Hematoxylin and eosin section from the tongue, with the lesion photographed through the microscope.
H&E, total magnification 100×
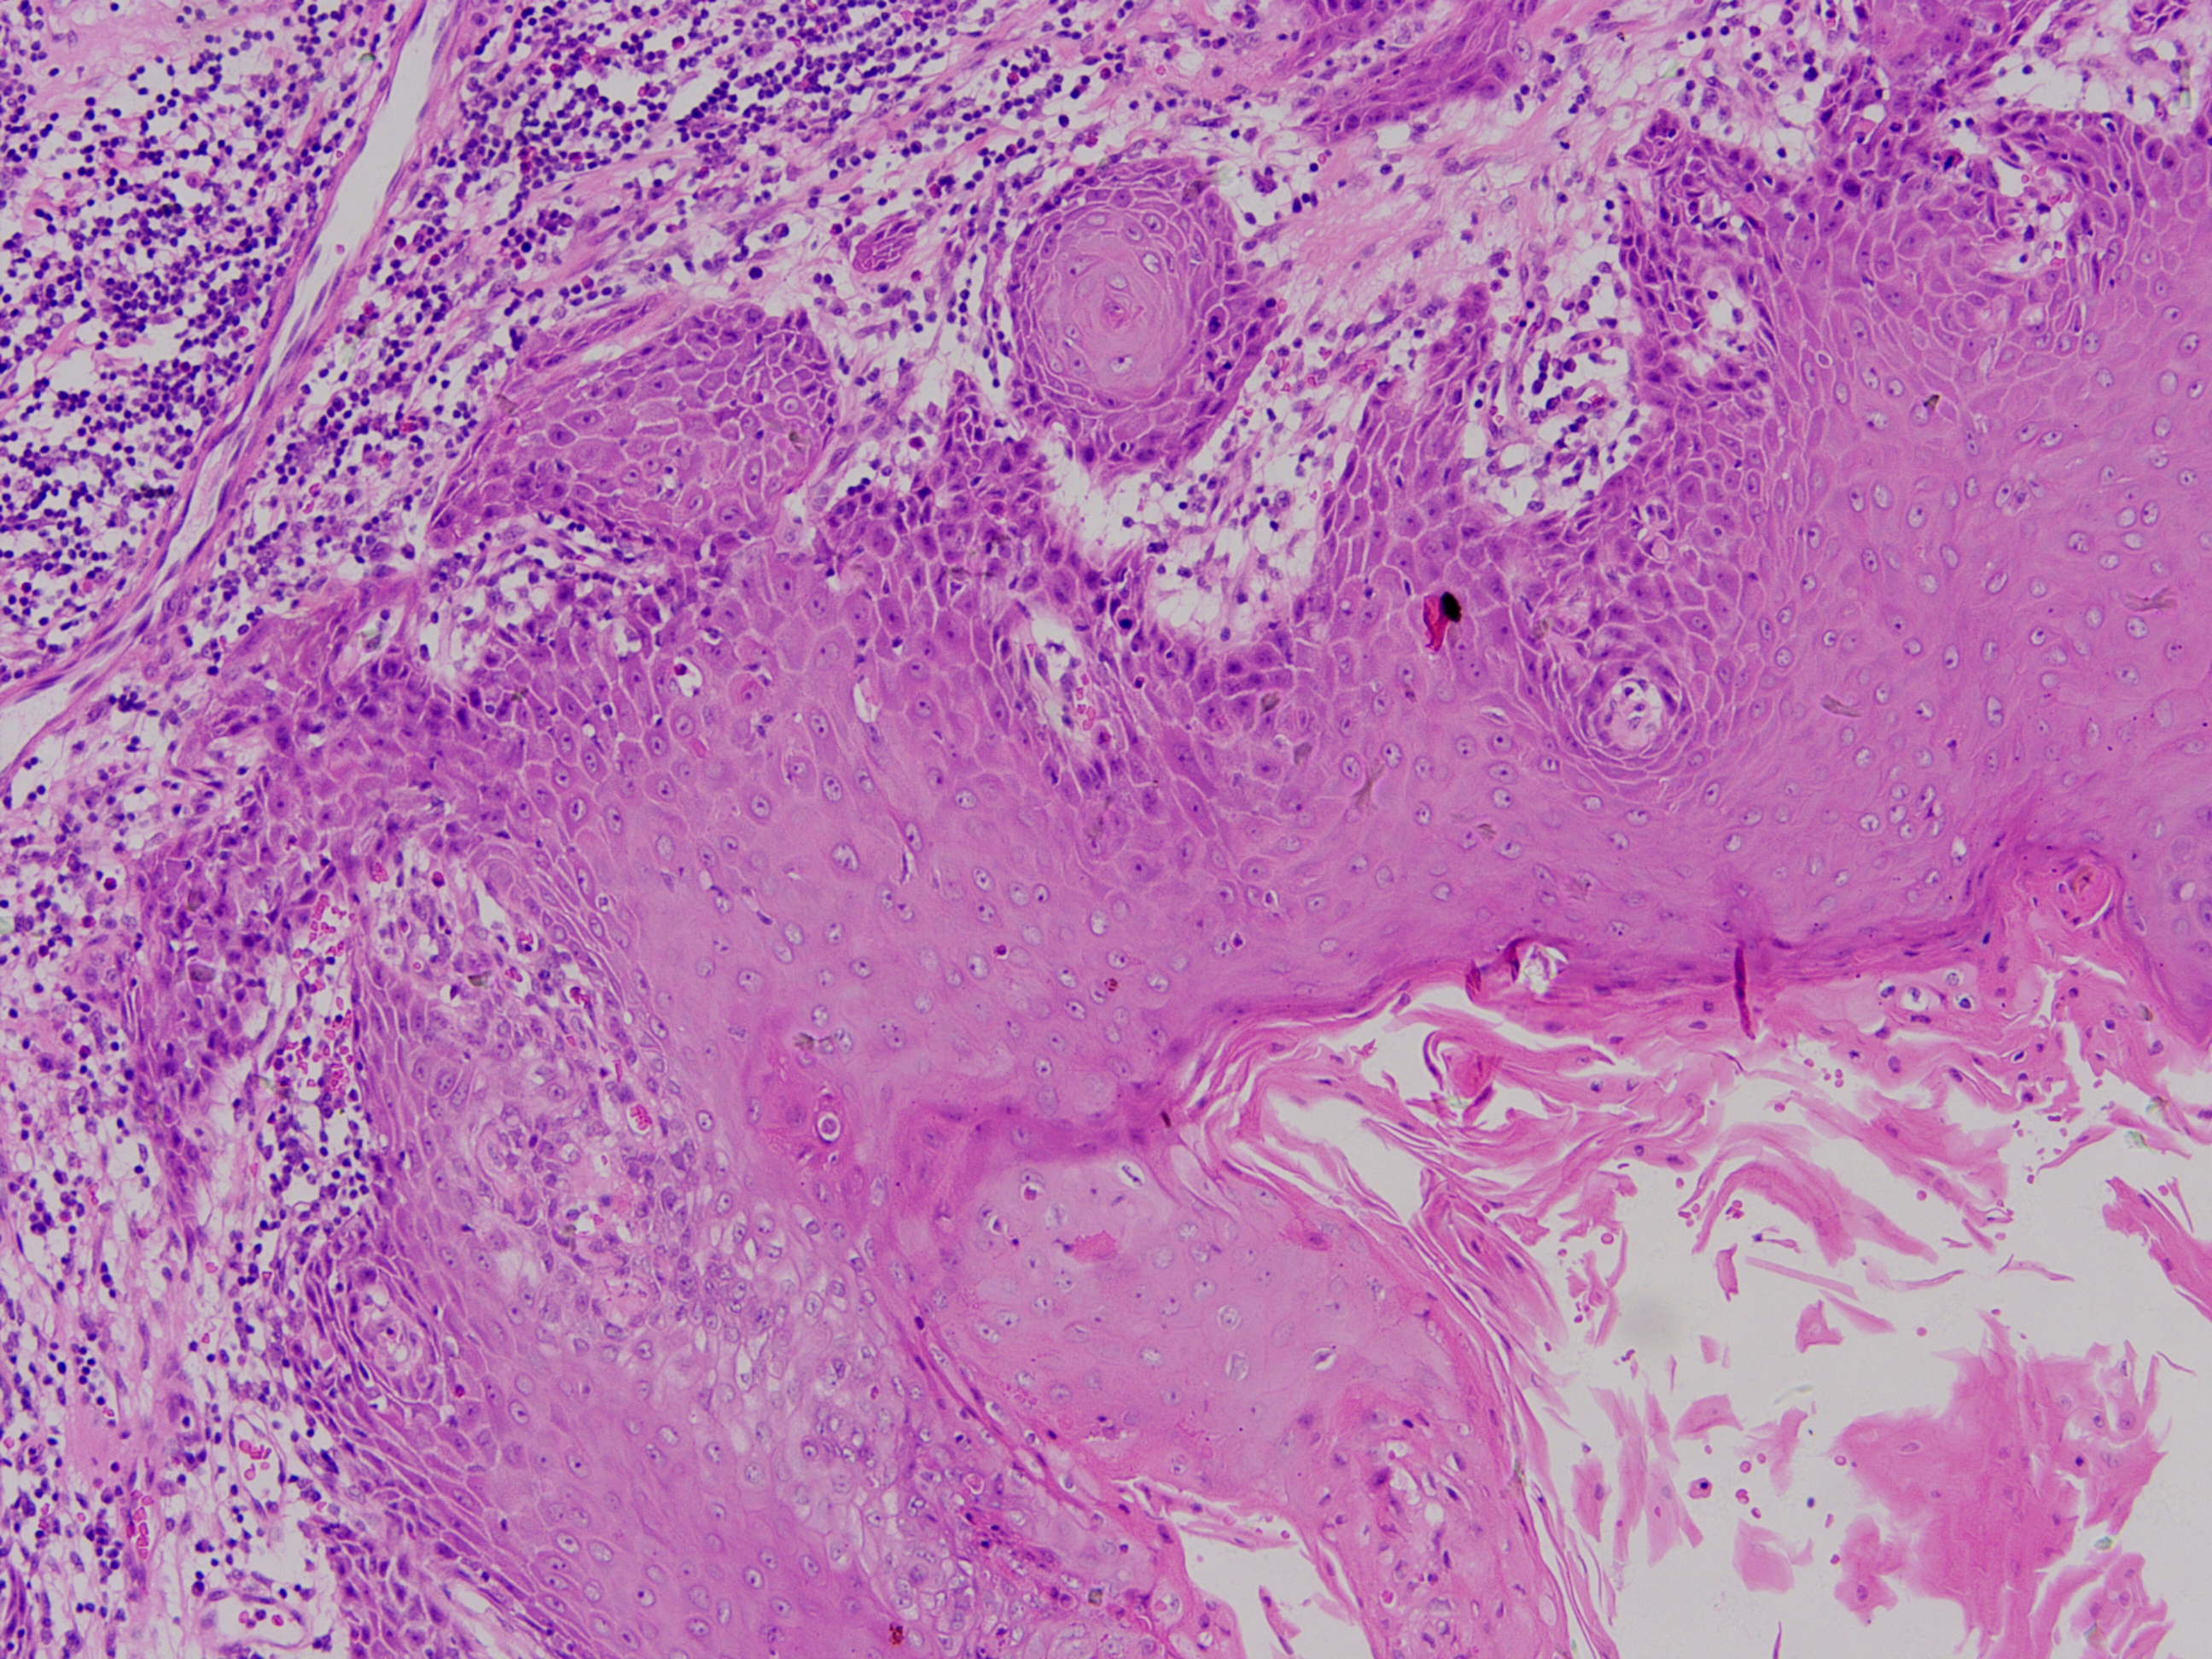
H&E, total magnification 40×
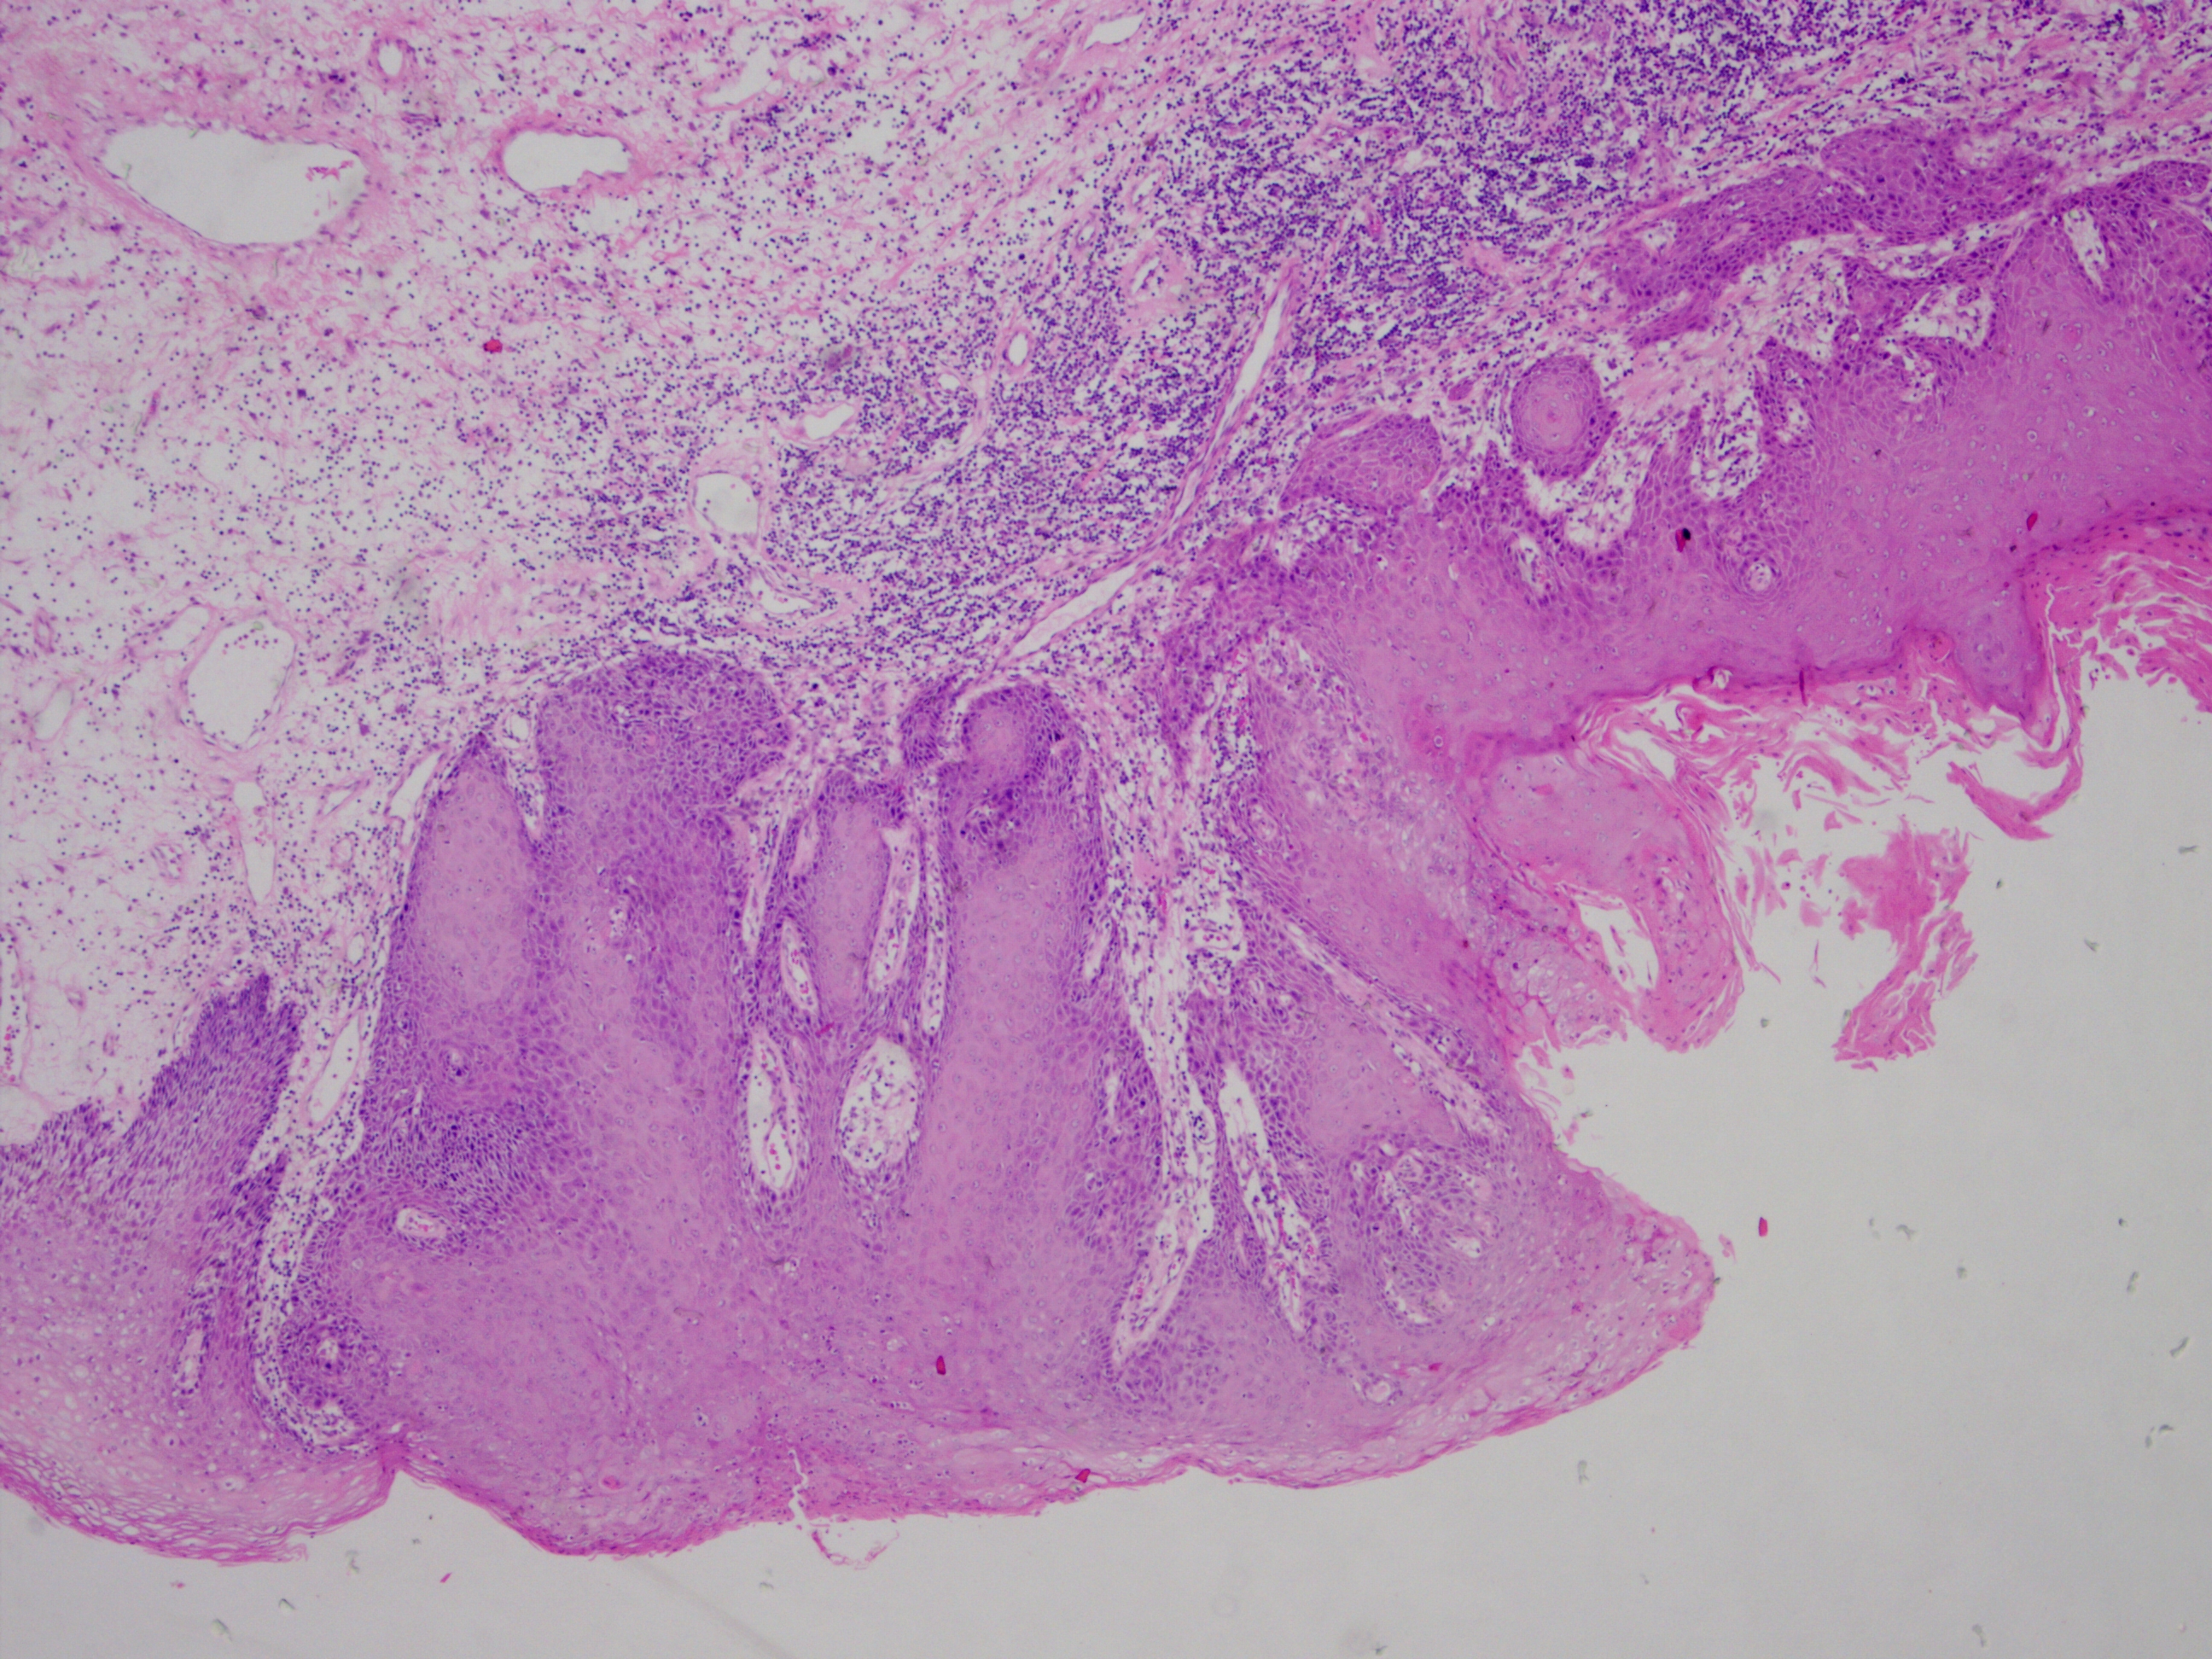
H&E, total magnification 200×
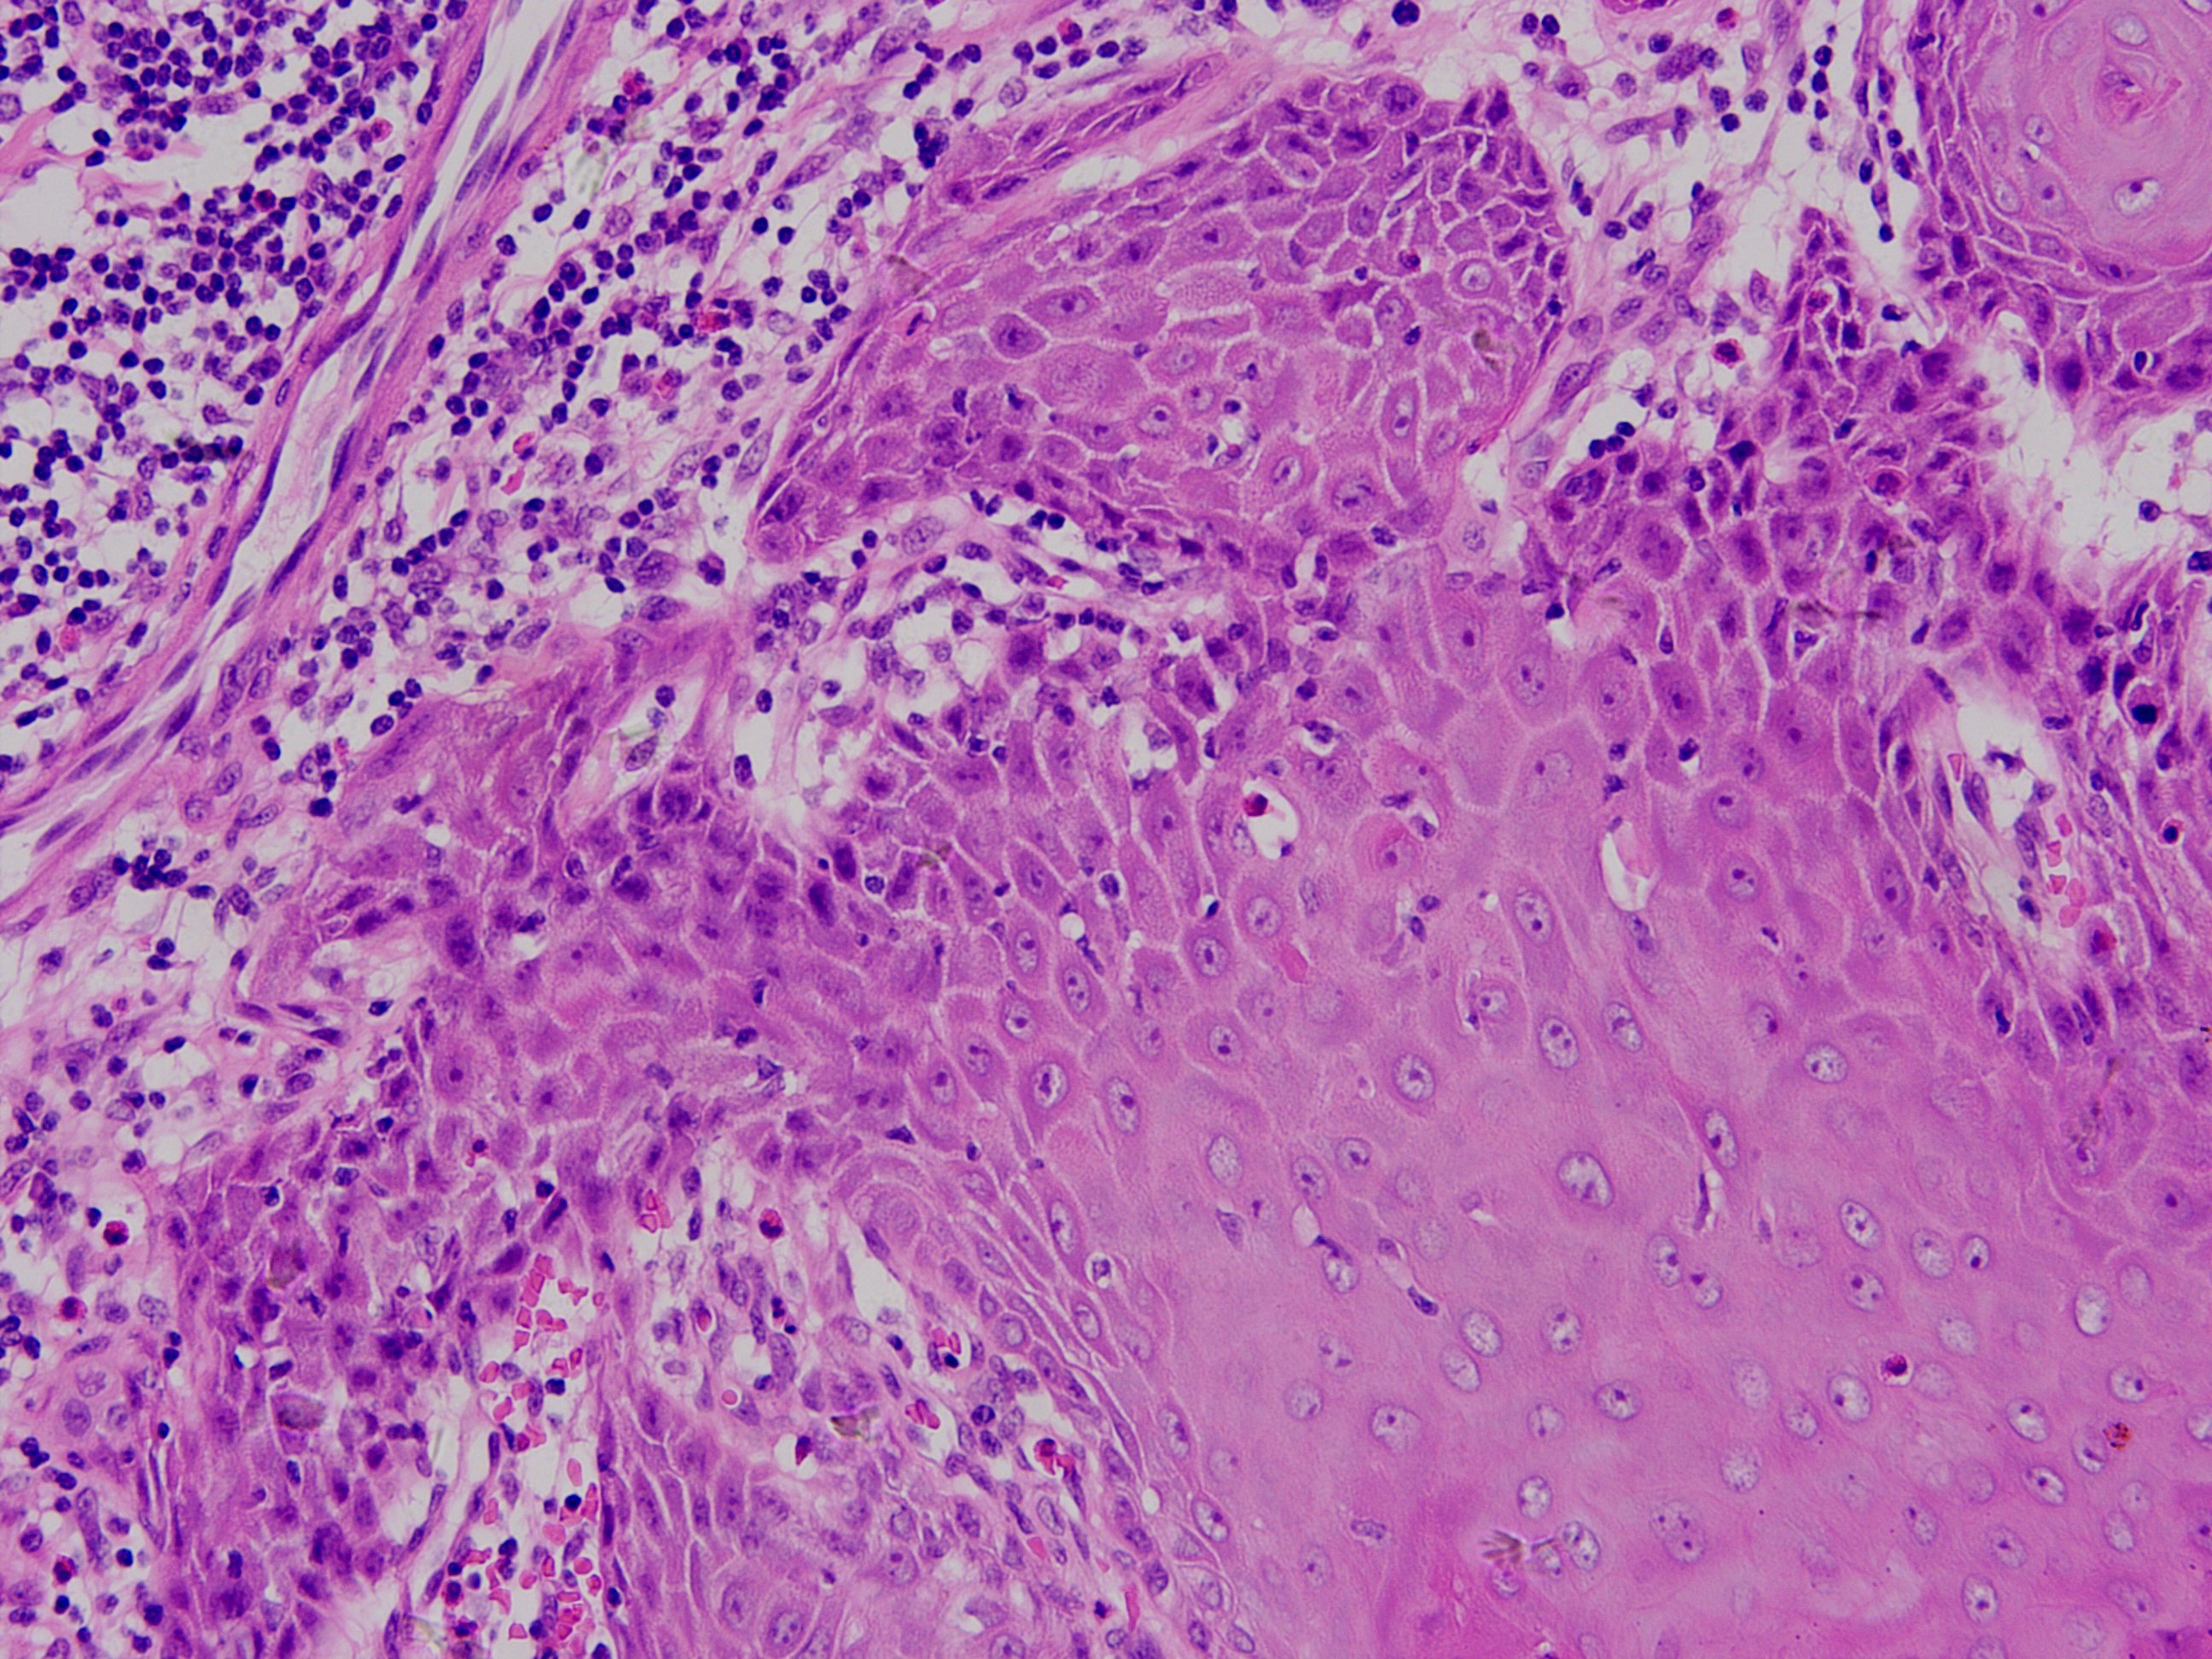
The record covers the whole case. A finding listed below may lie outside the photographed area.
The diagnosis is well differentiated squamous cell carcinoma of the tongue. The patient's record lists lymph node metastasis. No evidence of vascular invasion or perineural invasion (PNI) is recorded. The resection margin was recorded as clear of tumor.